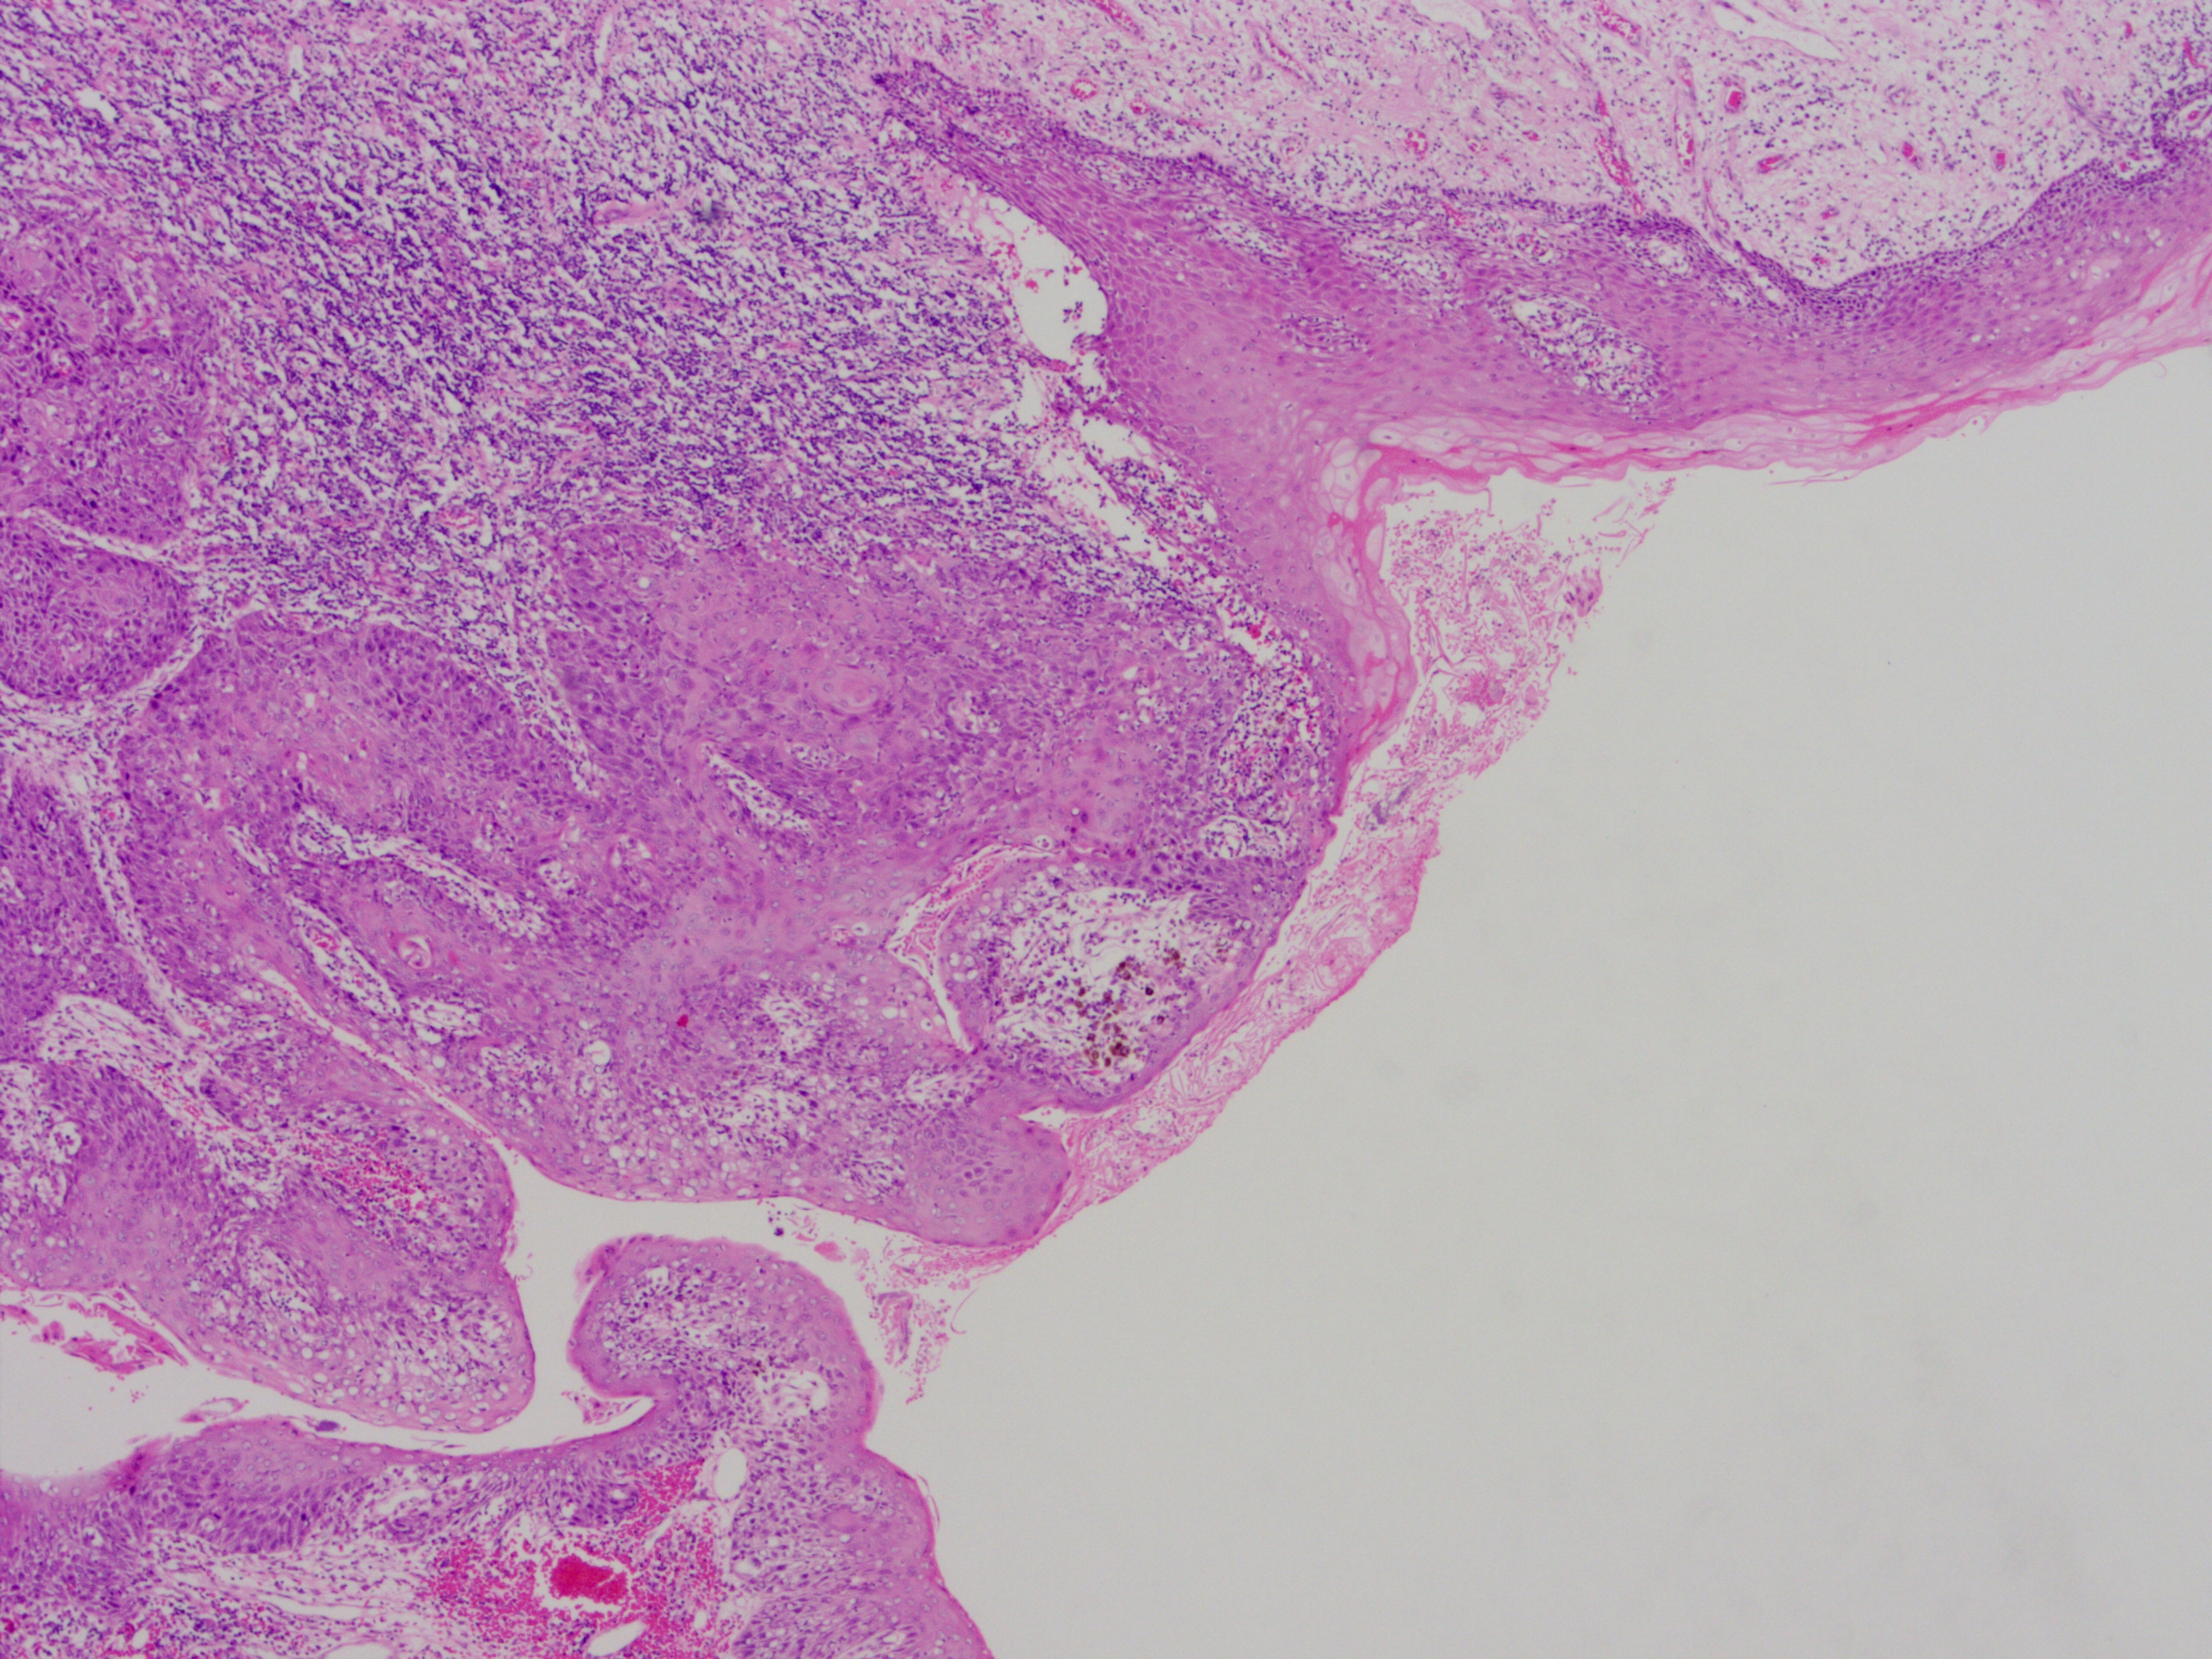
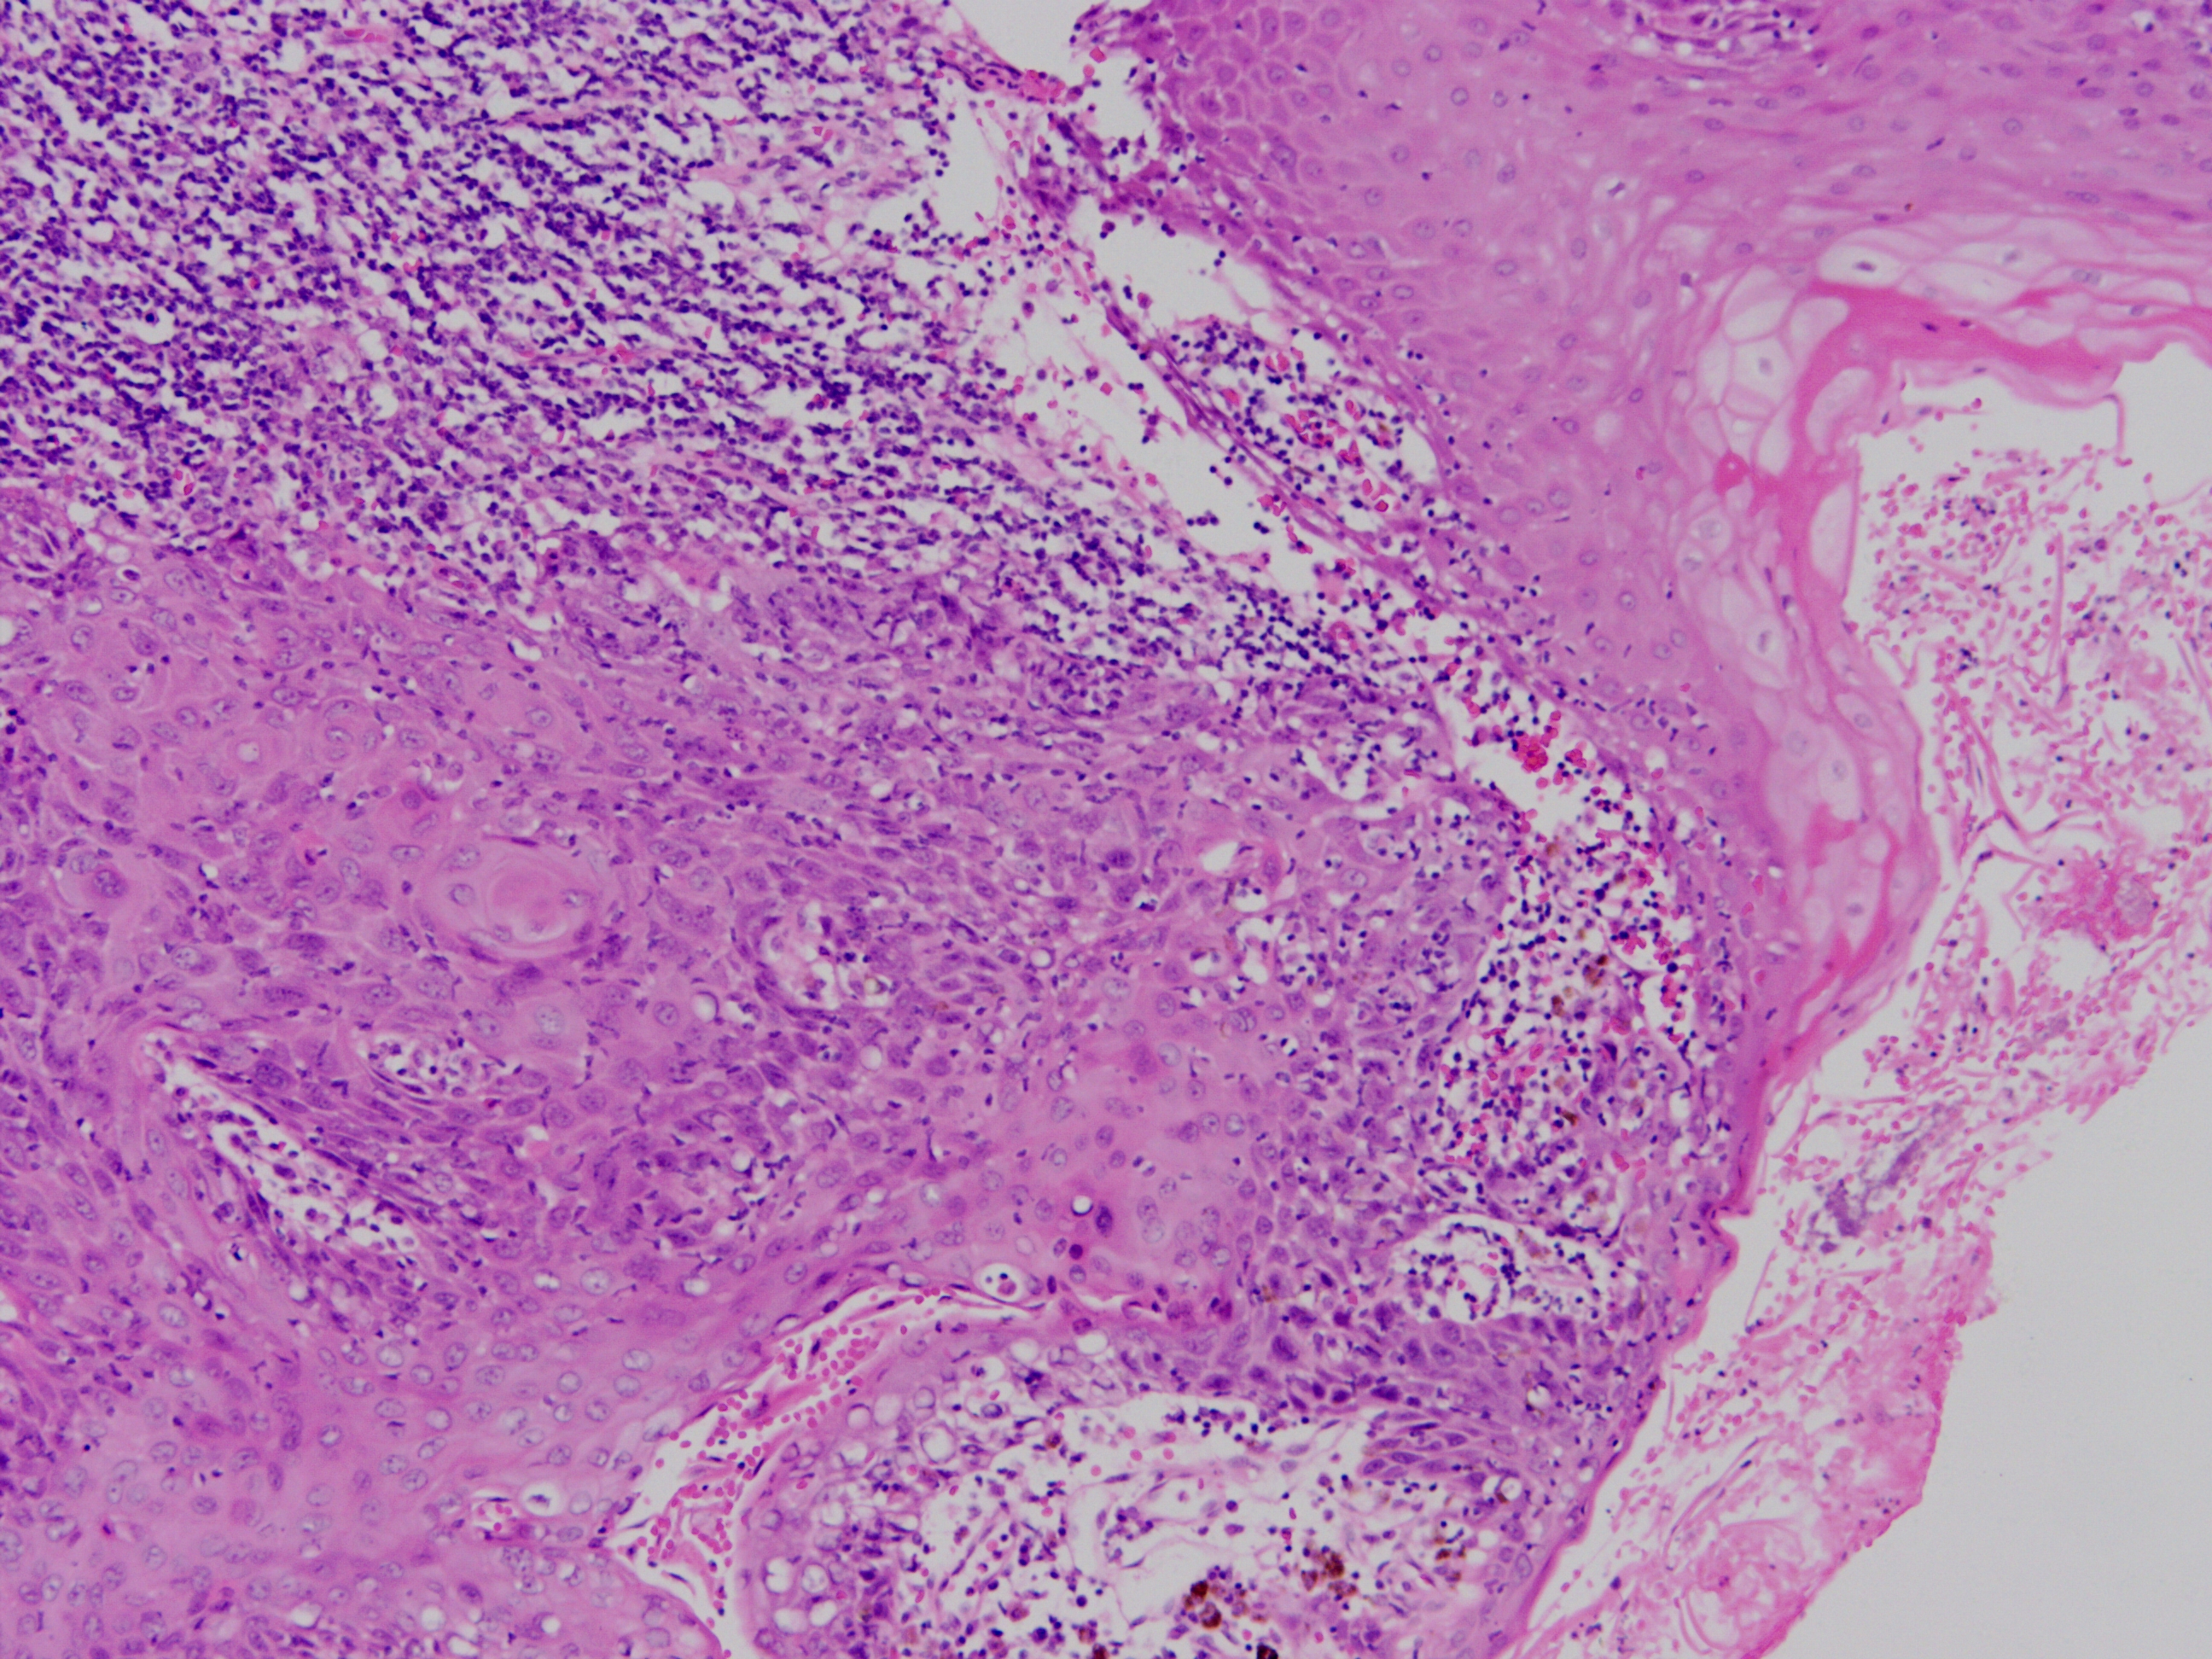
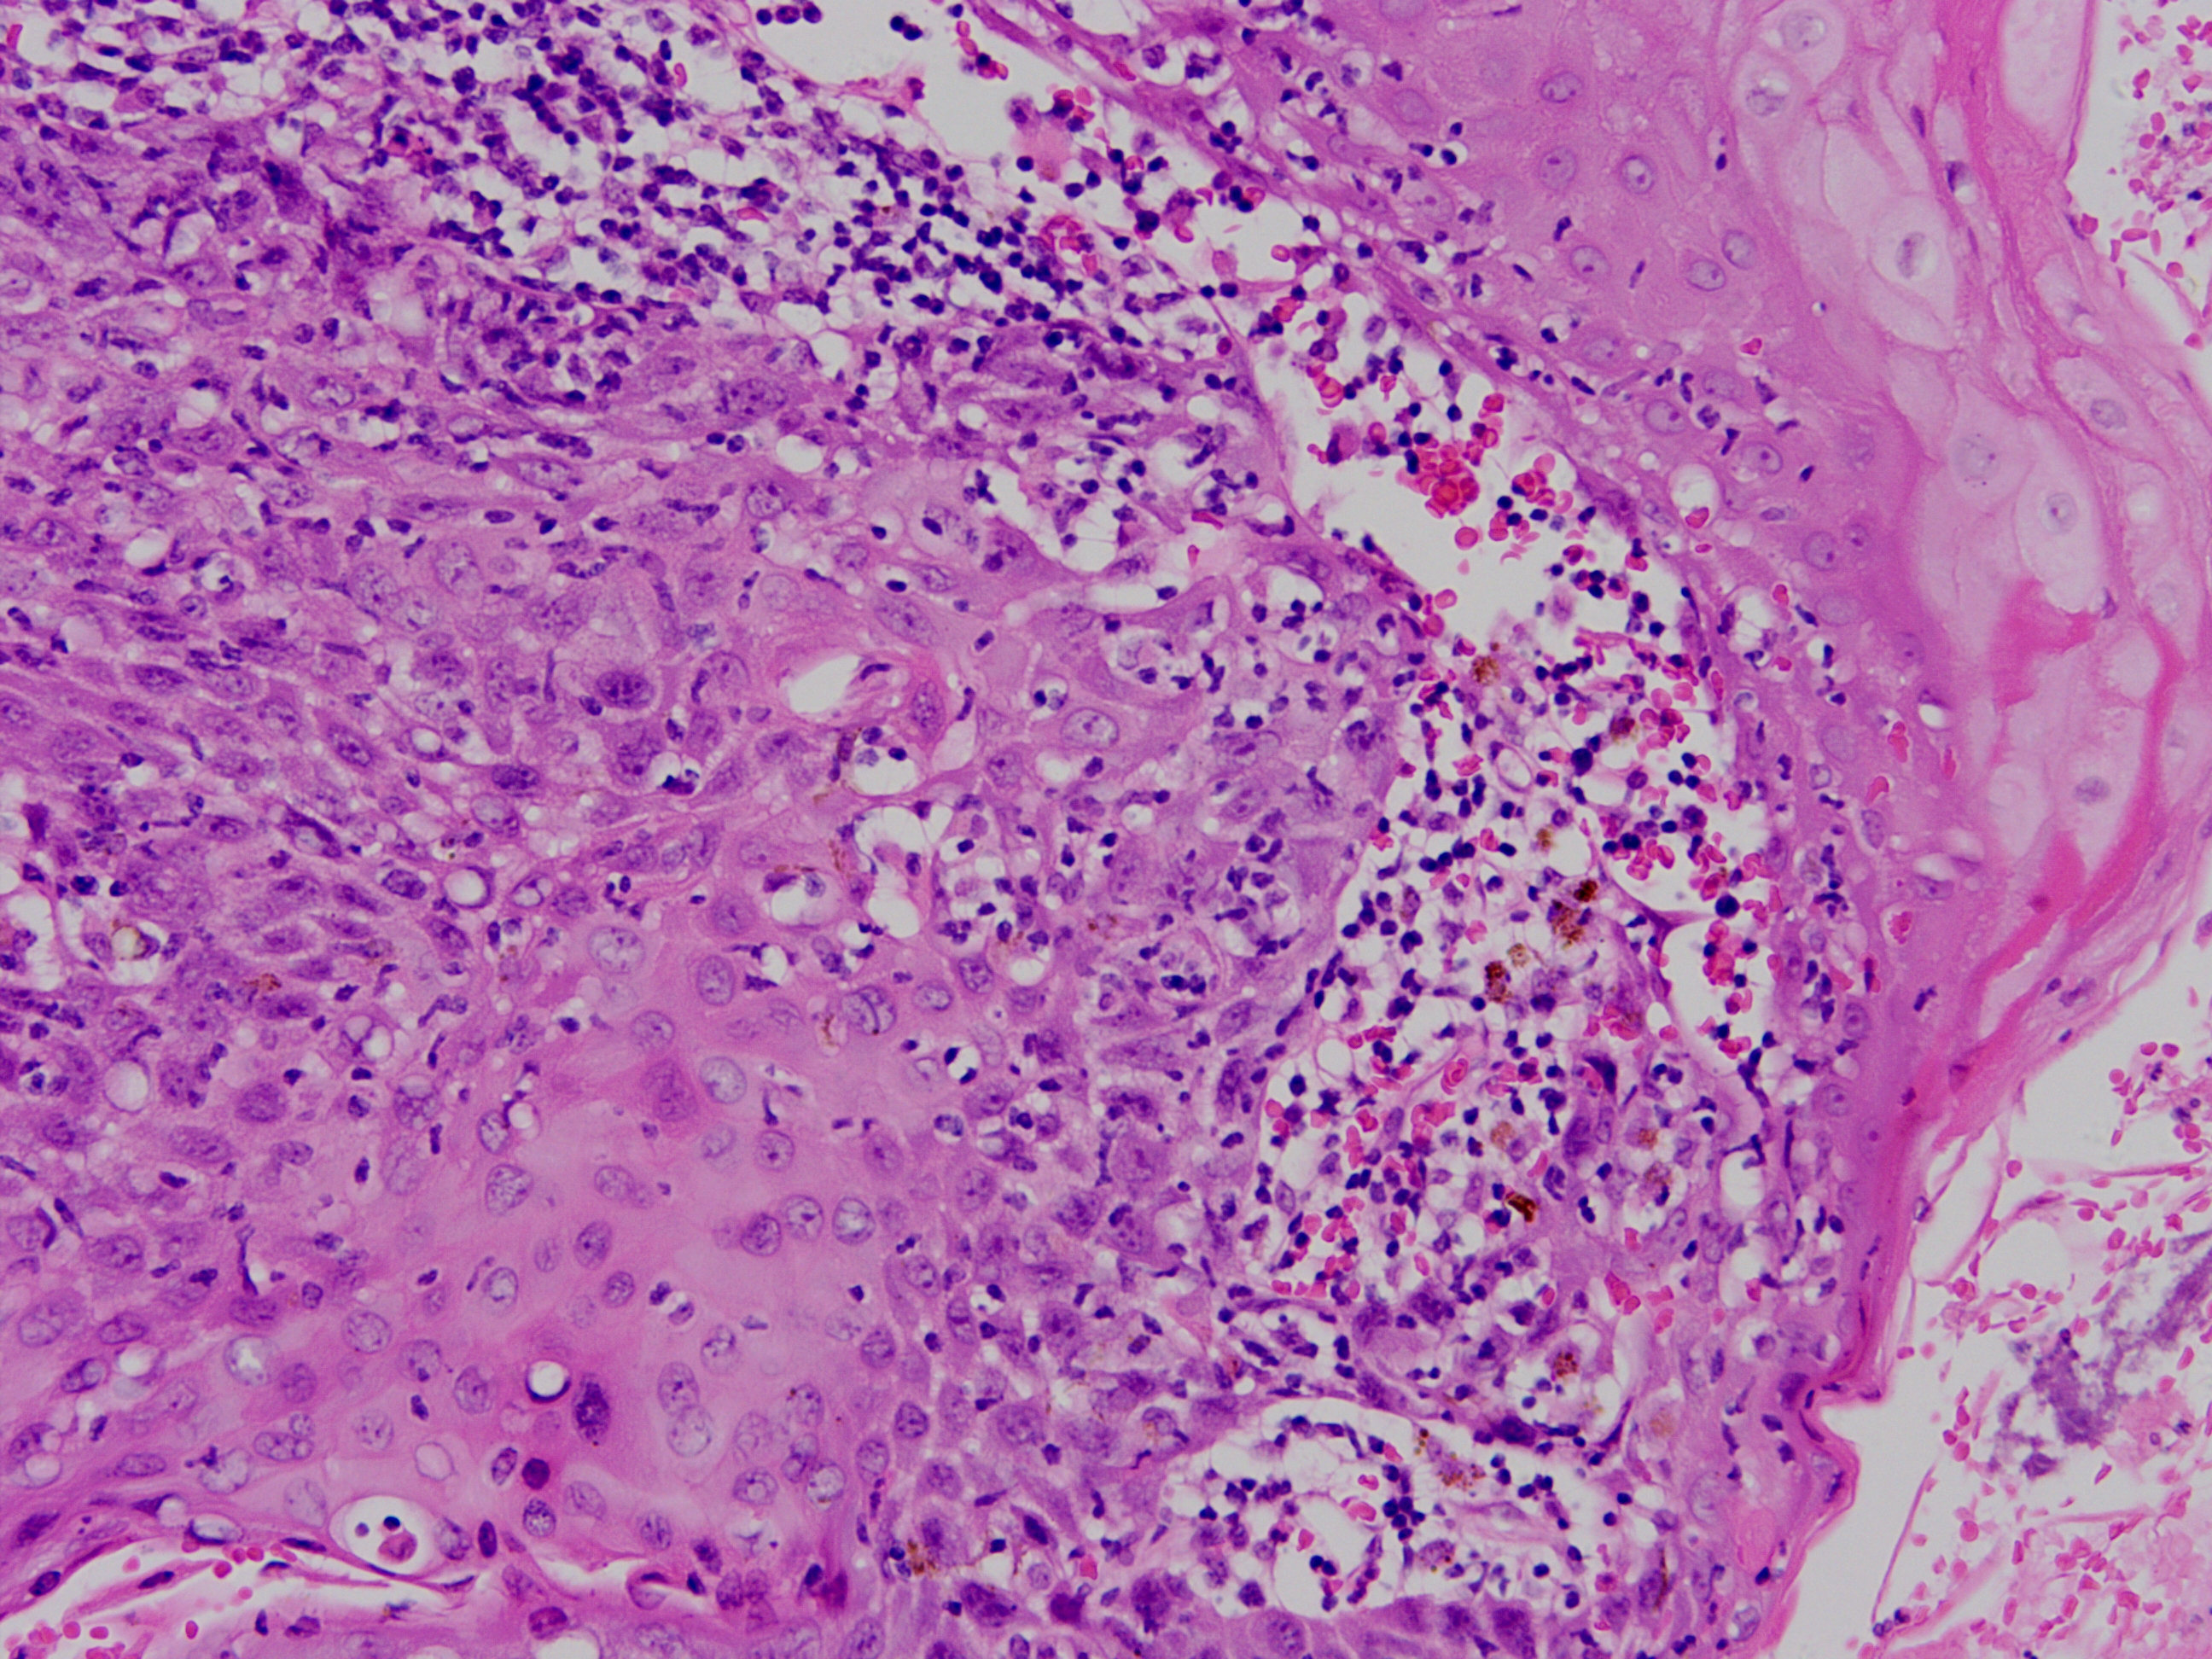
Three views of one area at ×40, ×100 and ×200, in that order: a lesion removed from the gingiva or jaw, stained with H&E, showing the lesion.
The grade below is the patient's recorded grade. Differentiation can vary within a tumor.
Pathology gave a diagnosis of well differentiated squamous cell carcinoma of the gingiva or jaw.